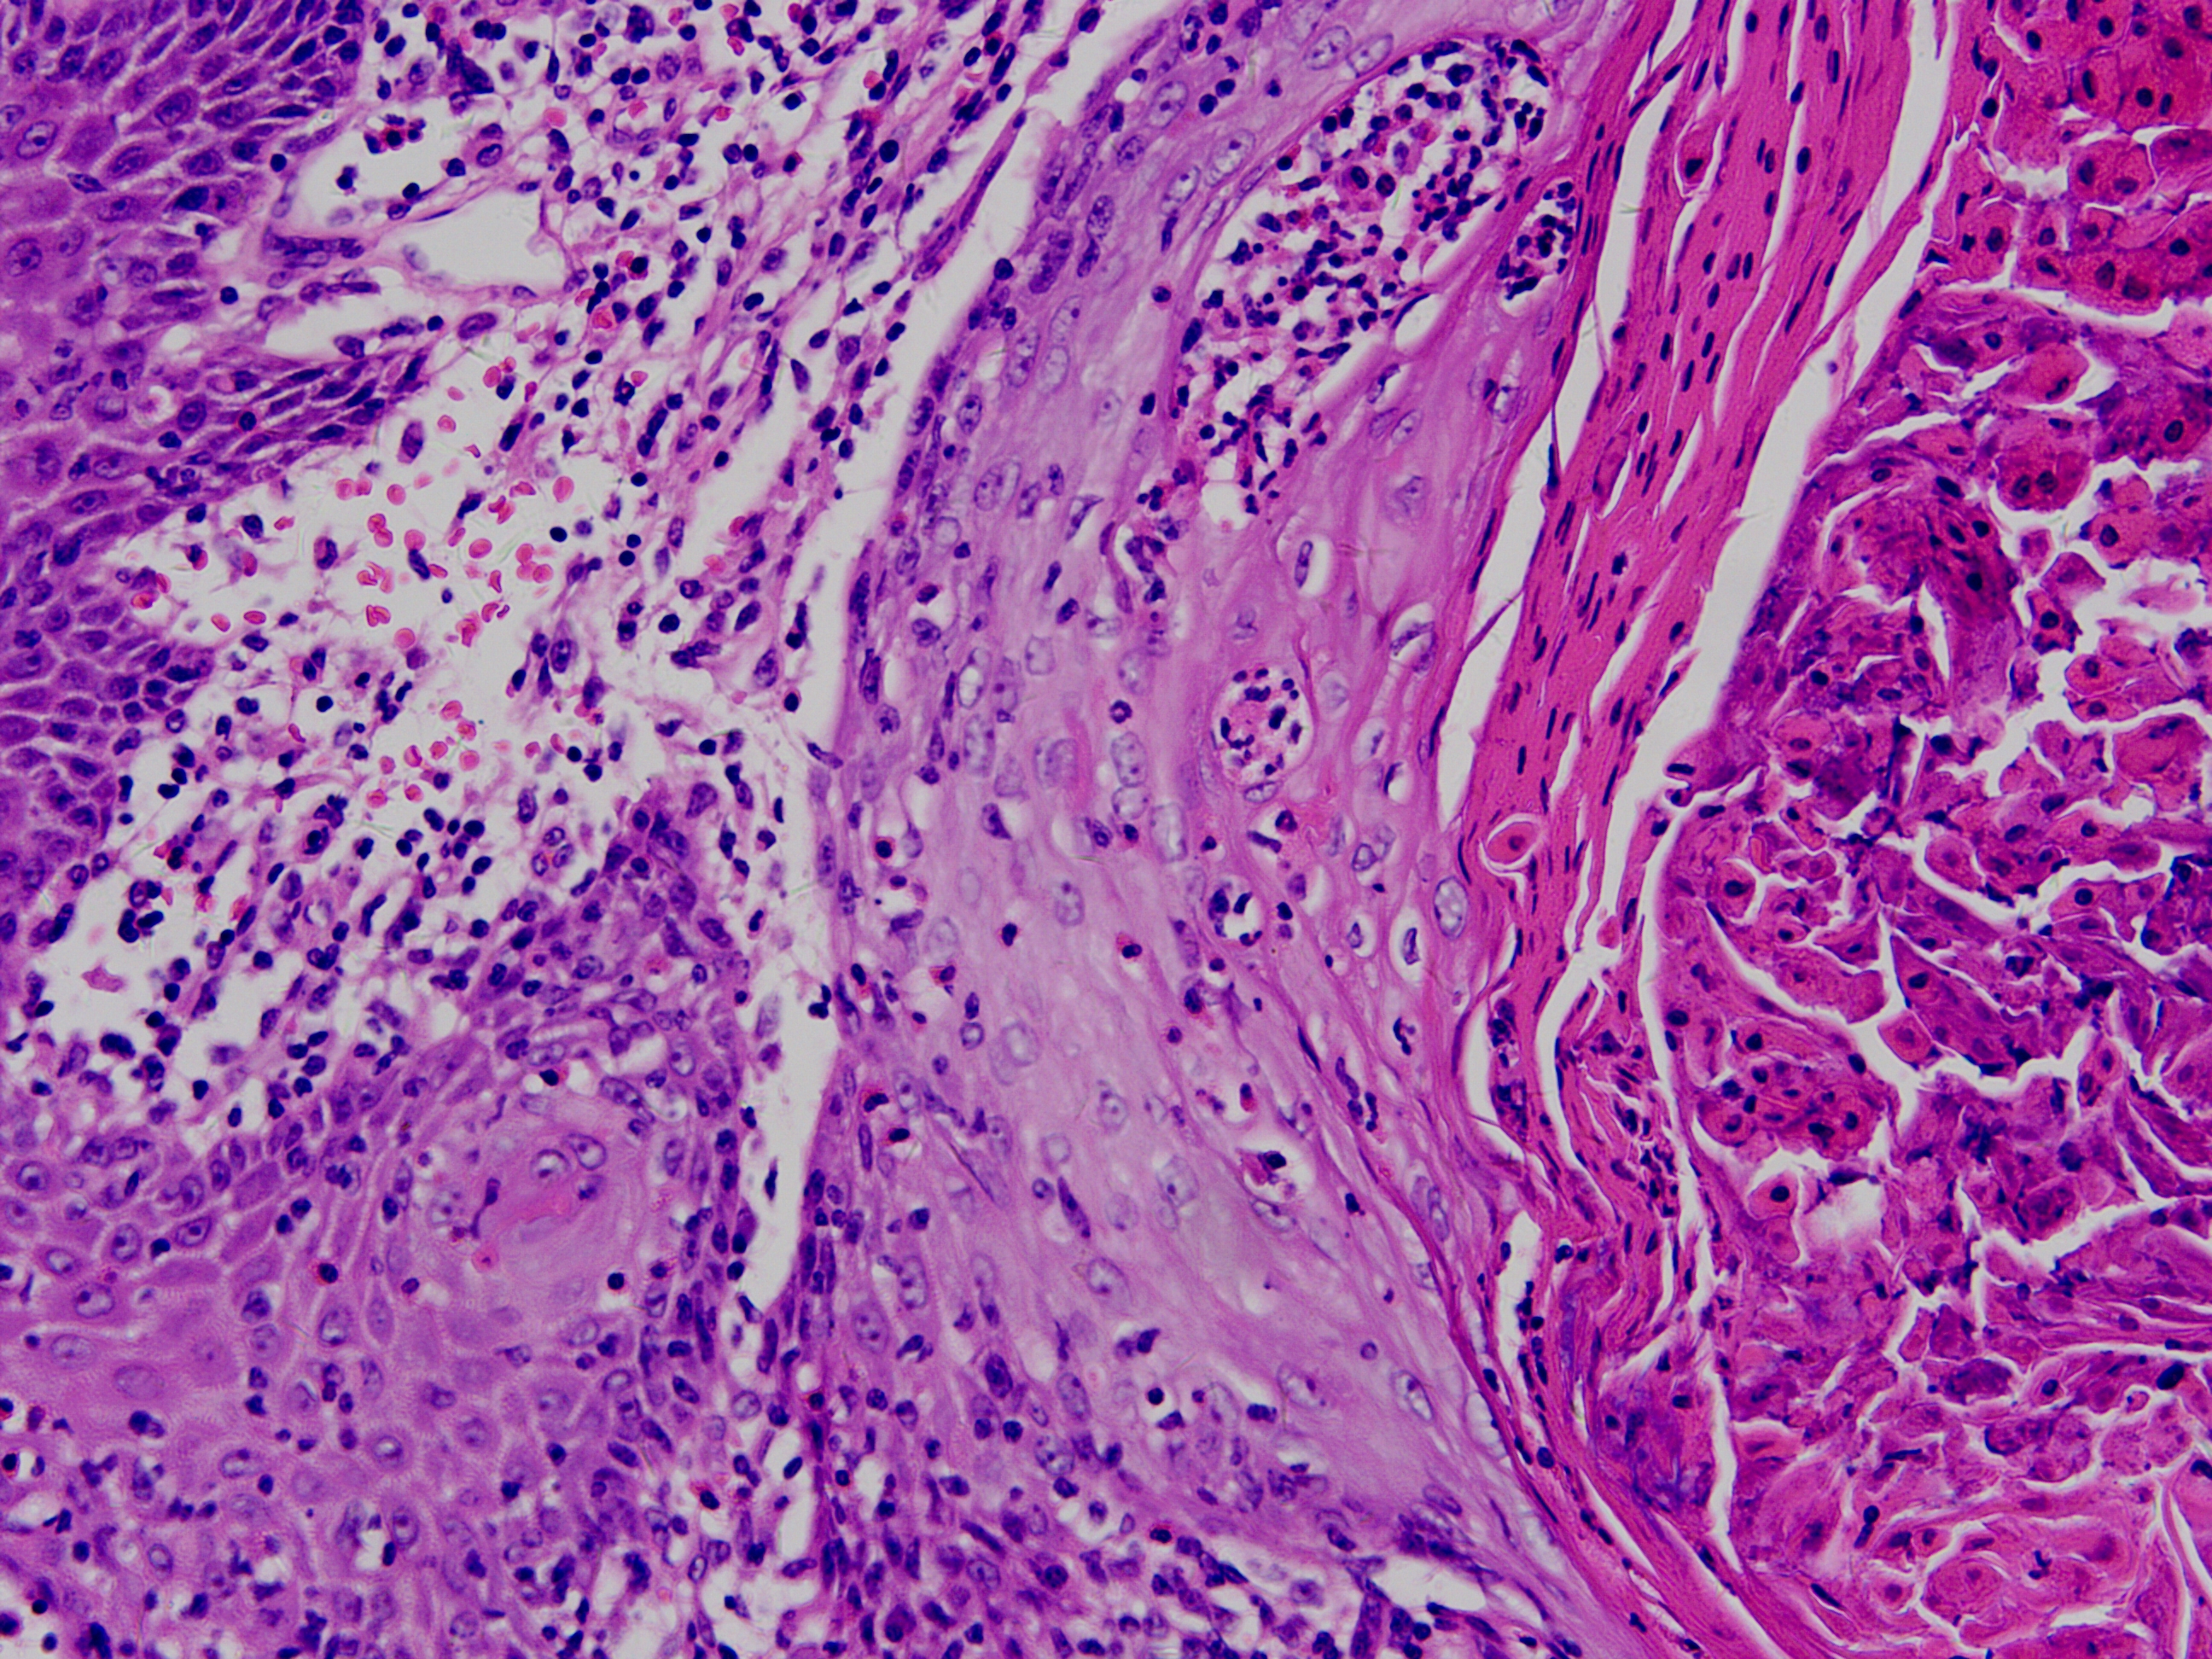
(H&E, original magnification ×200)
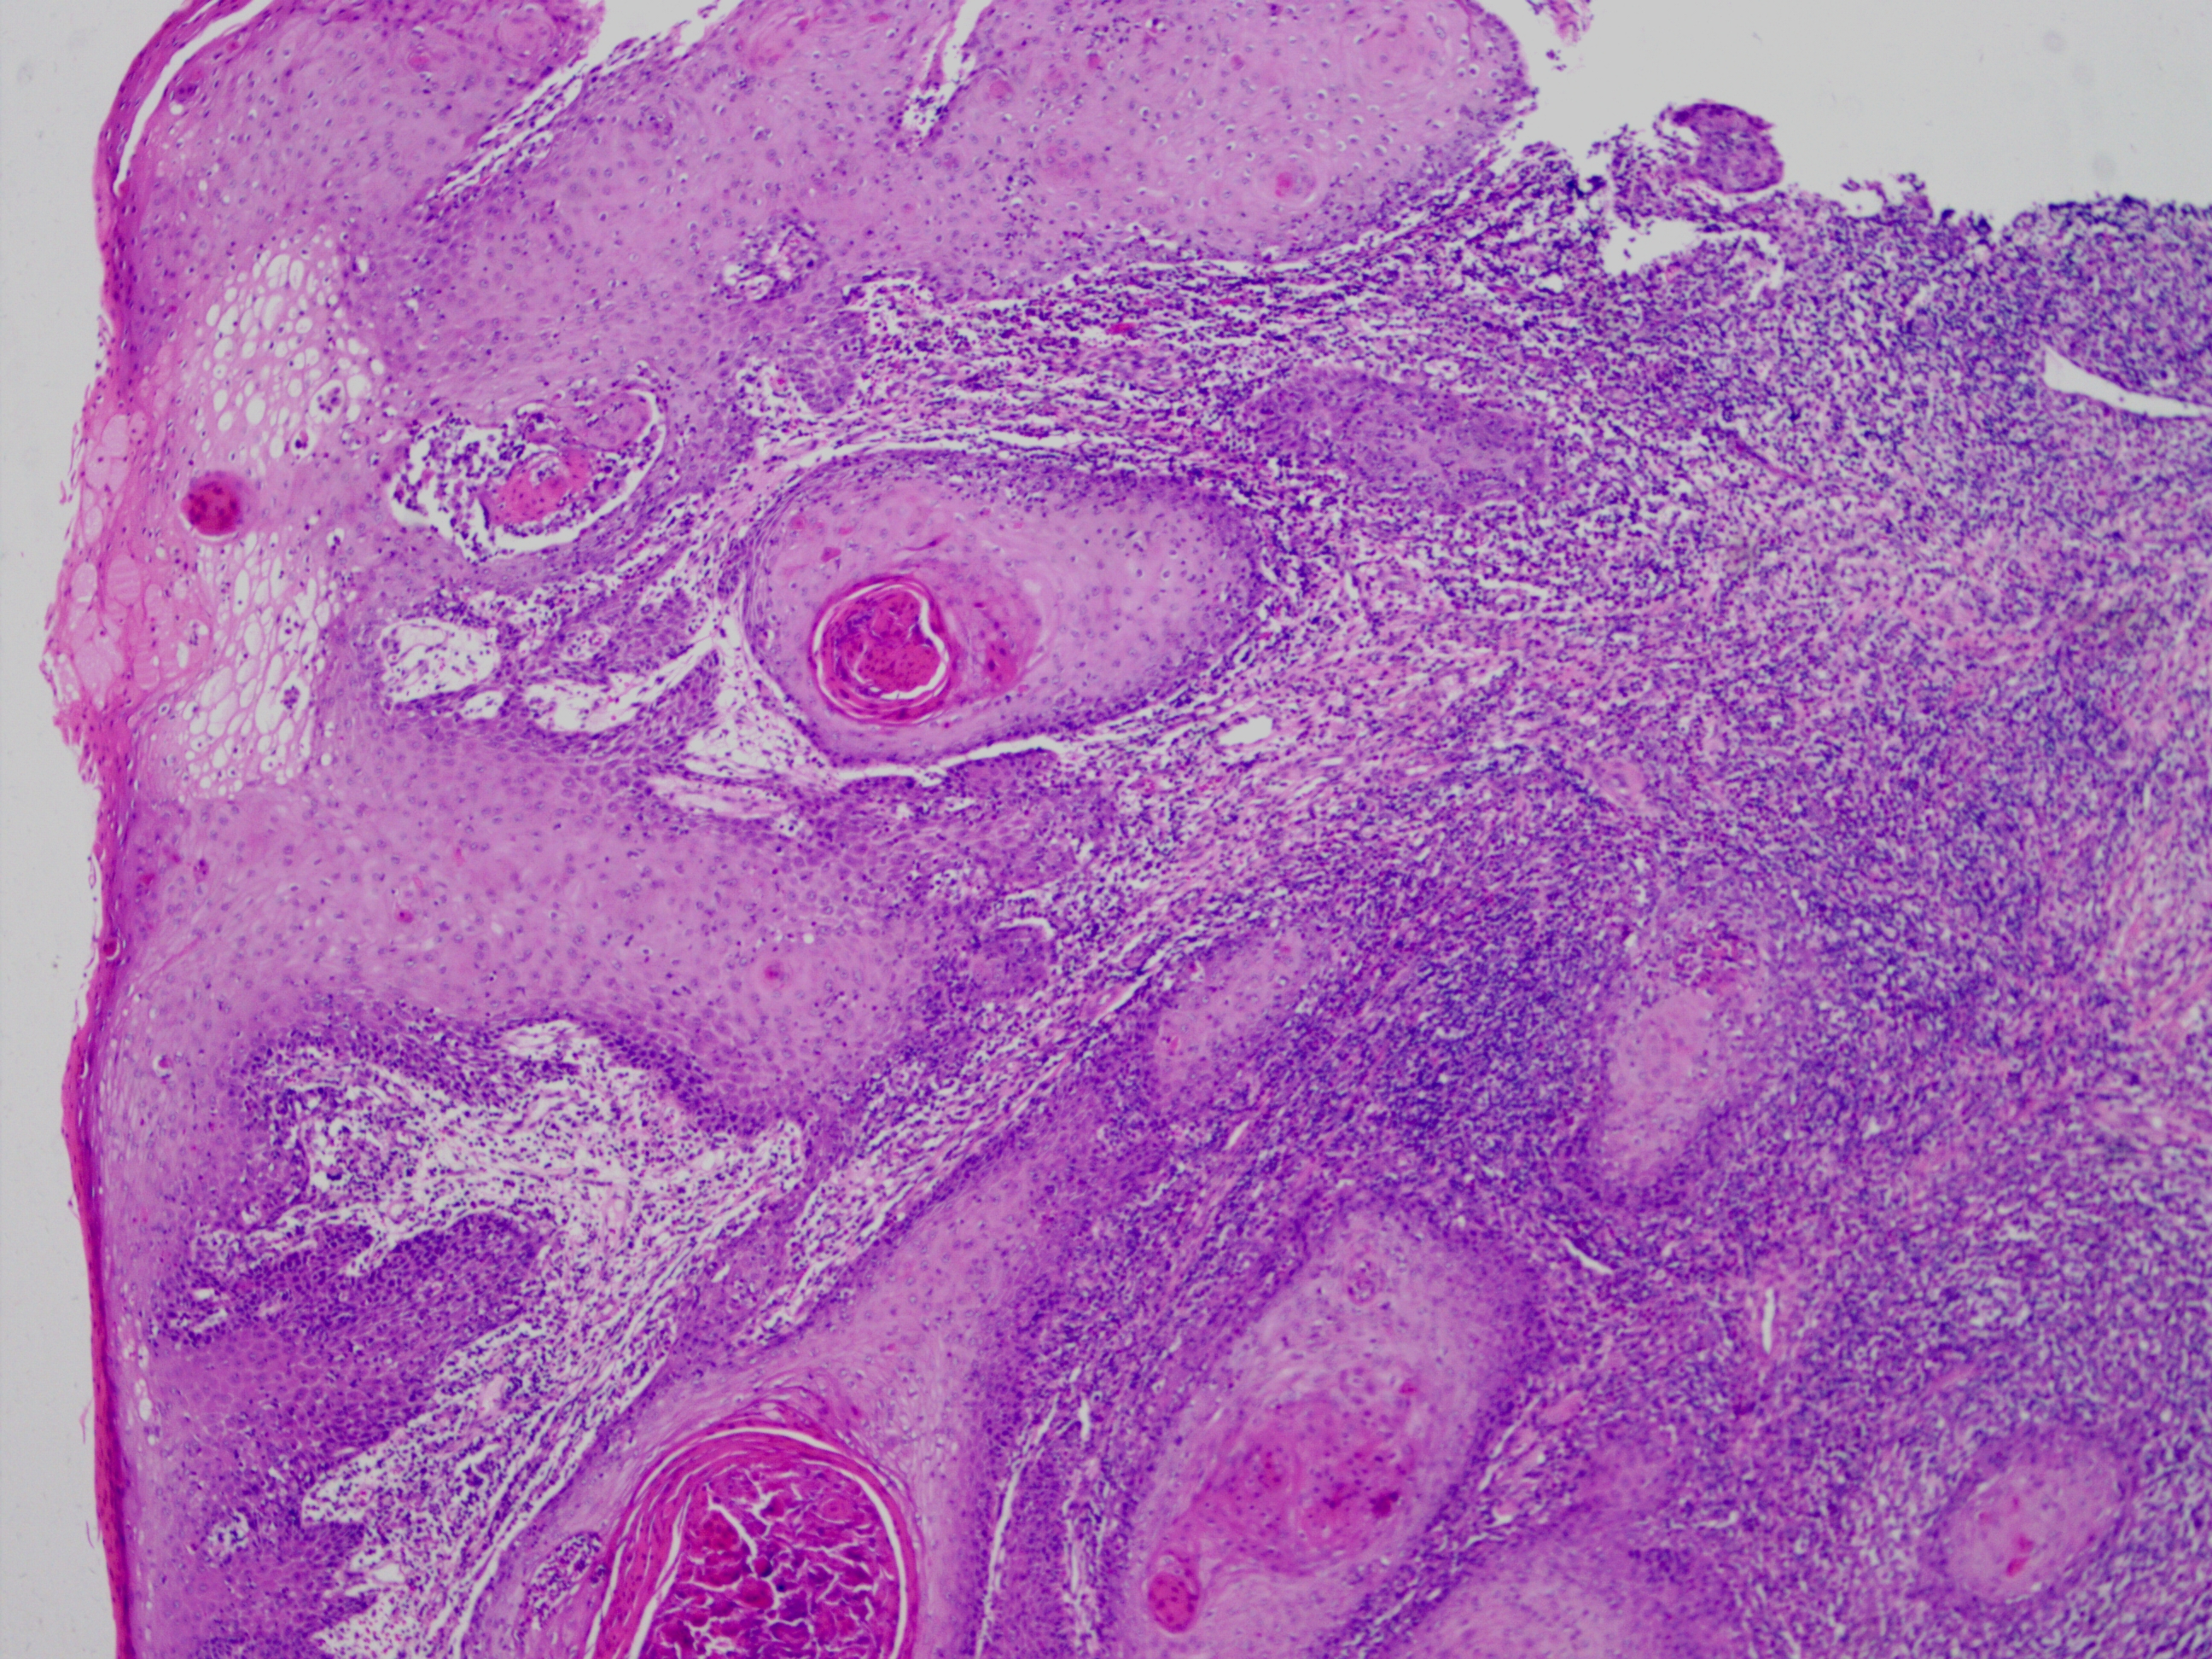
(H&E, original magnification ×40)
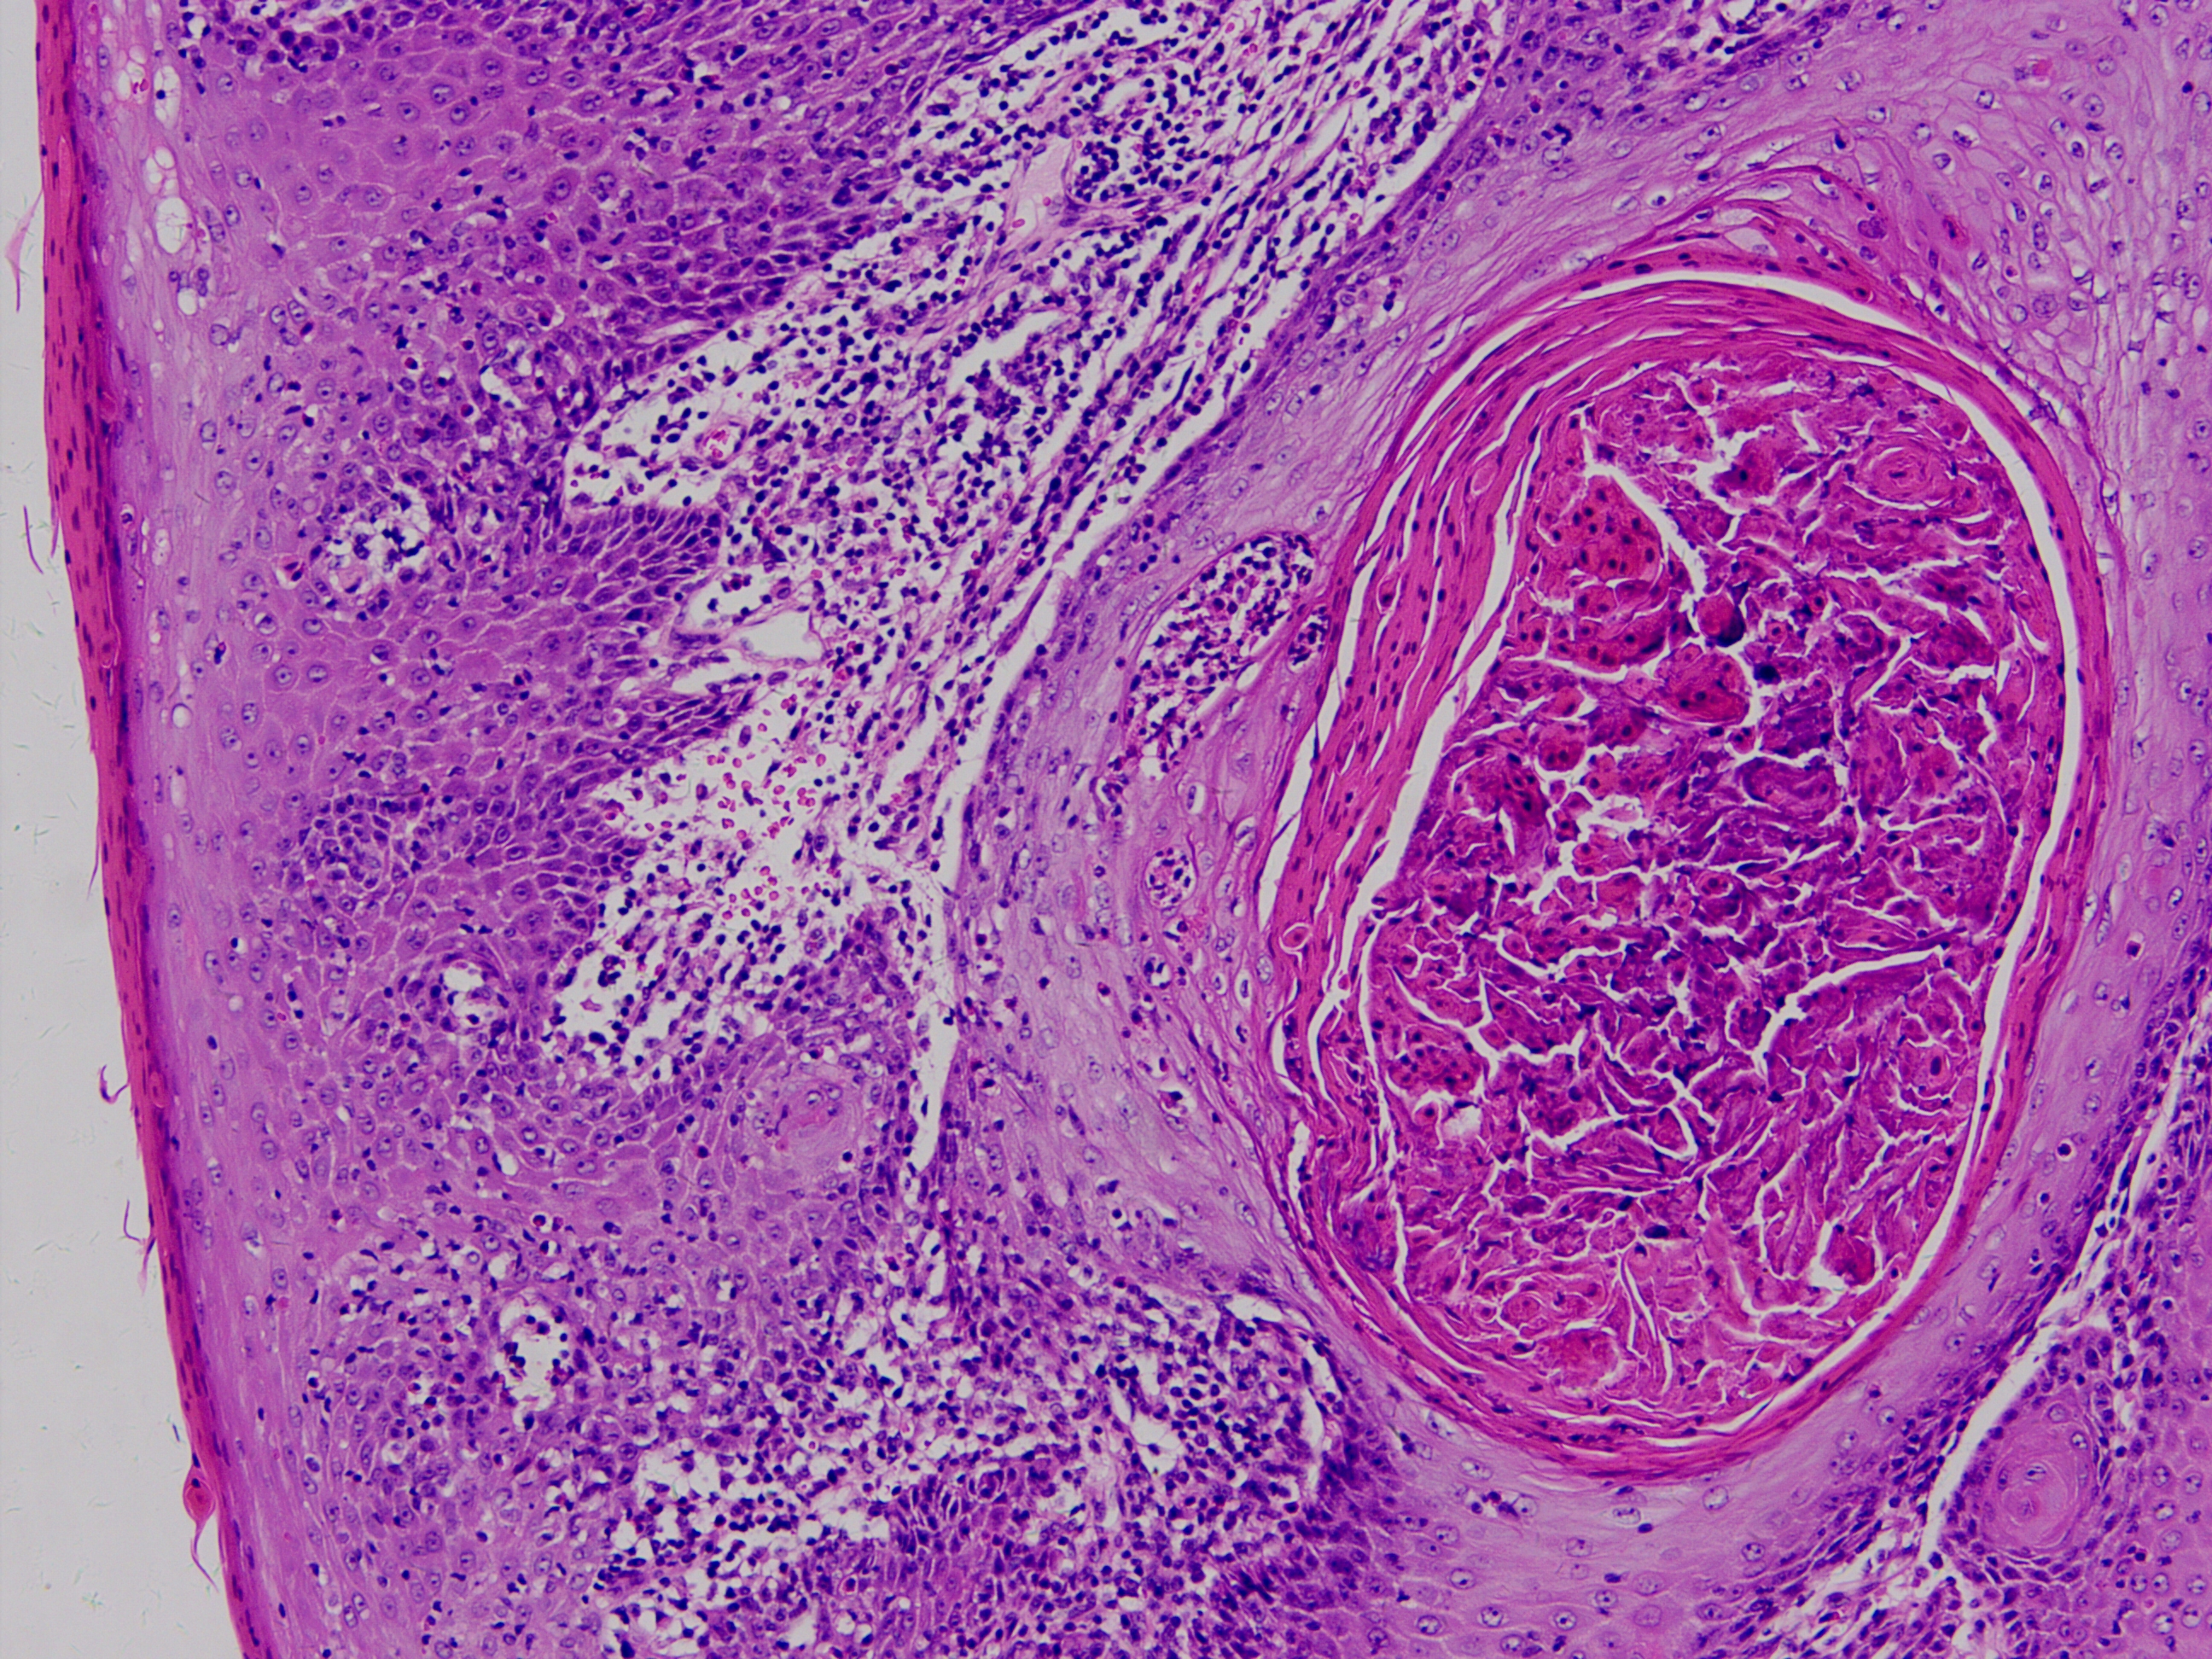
(H&E, original magnification ×100)
Histology of a lesion of the tongue (H&E). The pathologist photographed the tumor.
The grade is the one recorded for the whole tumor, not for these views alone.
The tumor was diagnosed as well differentiated squamous cell carcinoma (G1).